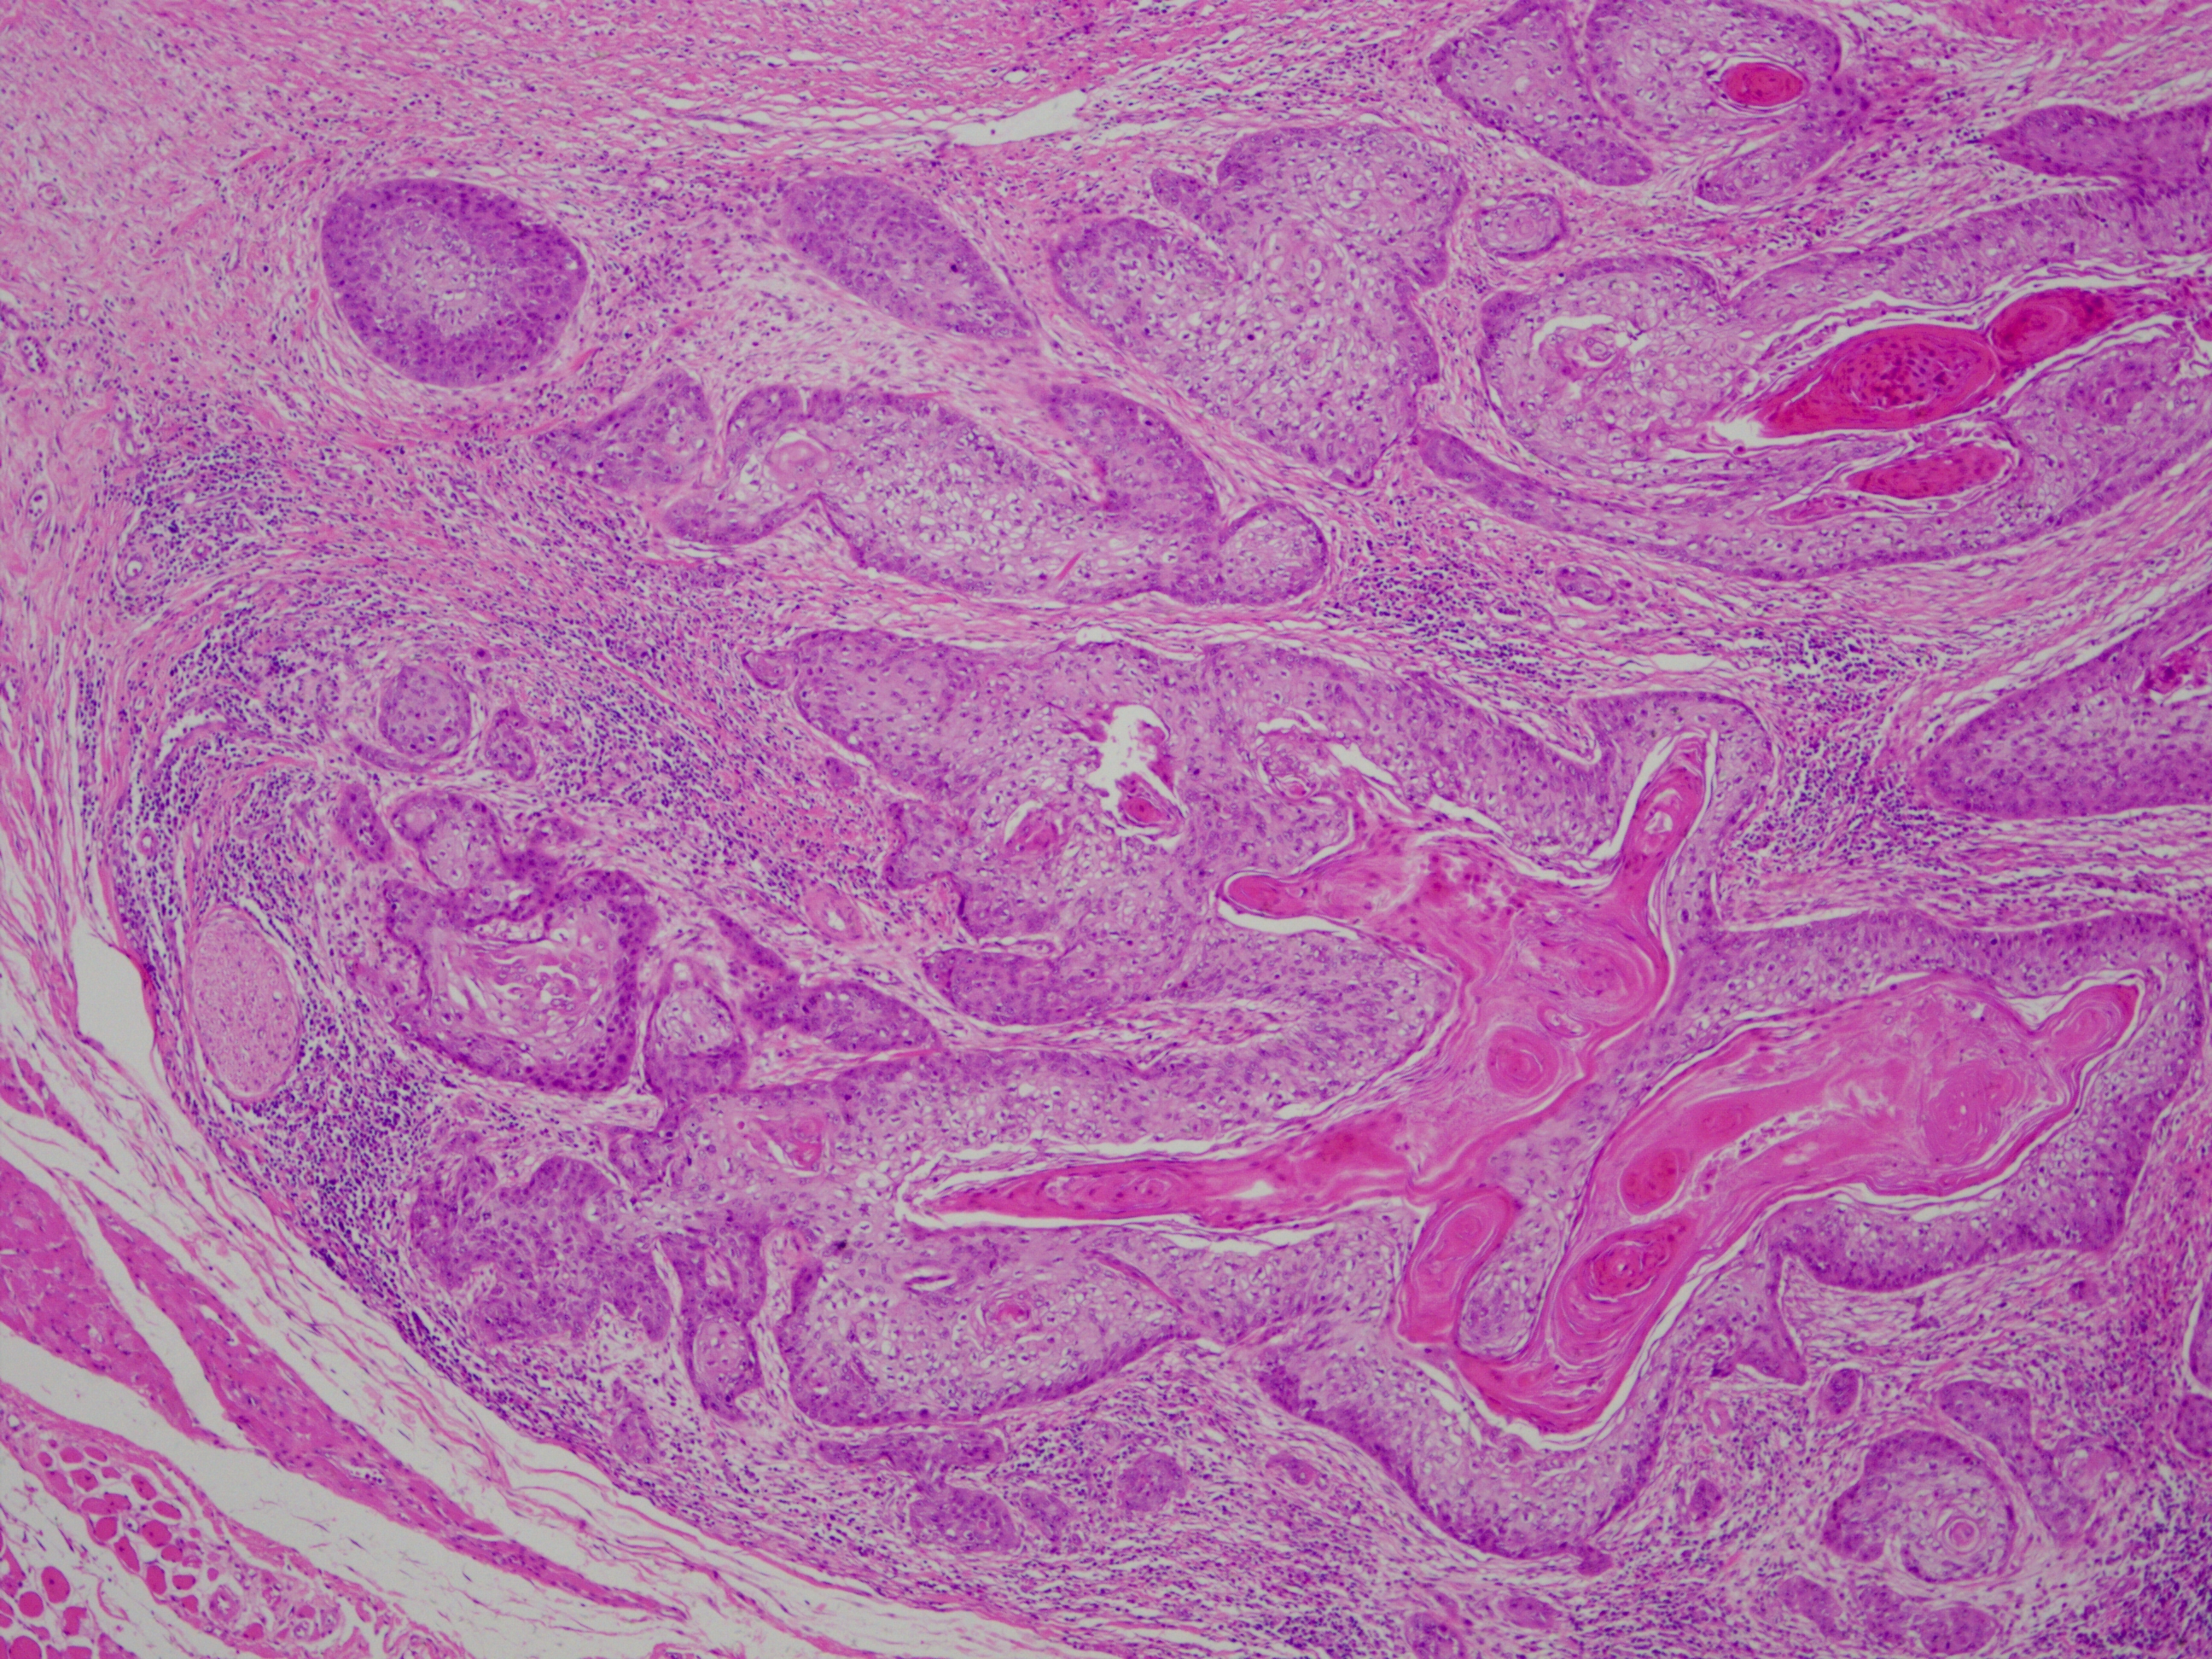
Figure 1. H&E, total magnification 40×.
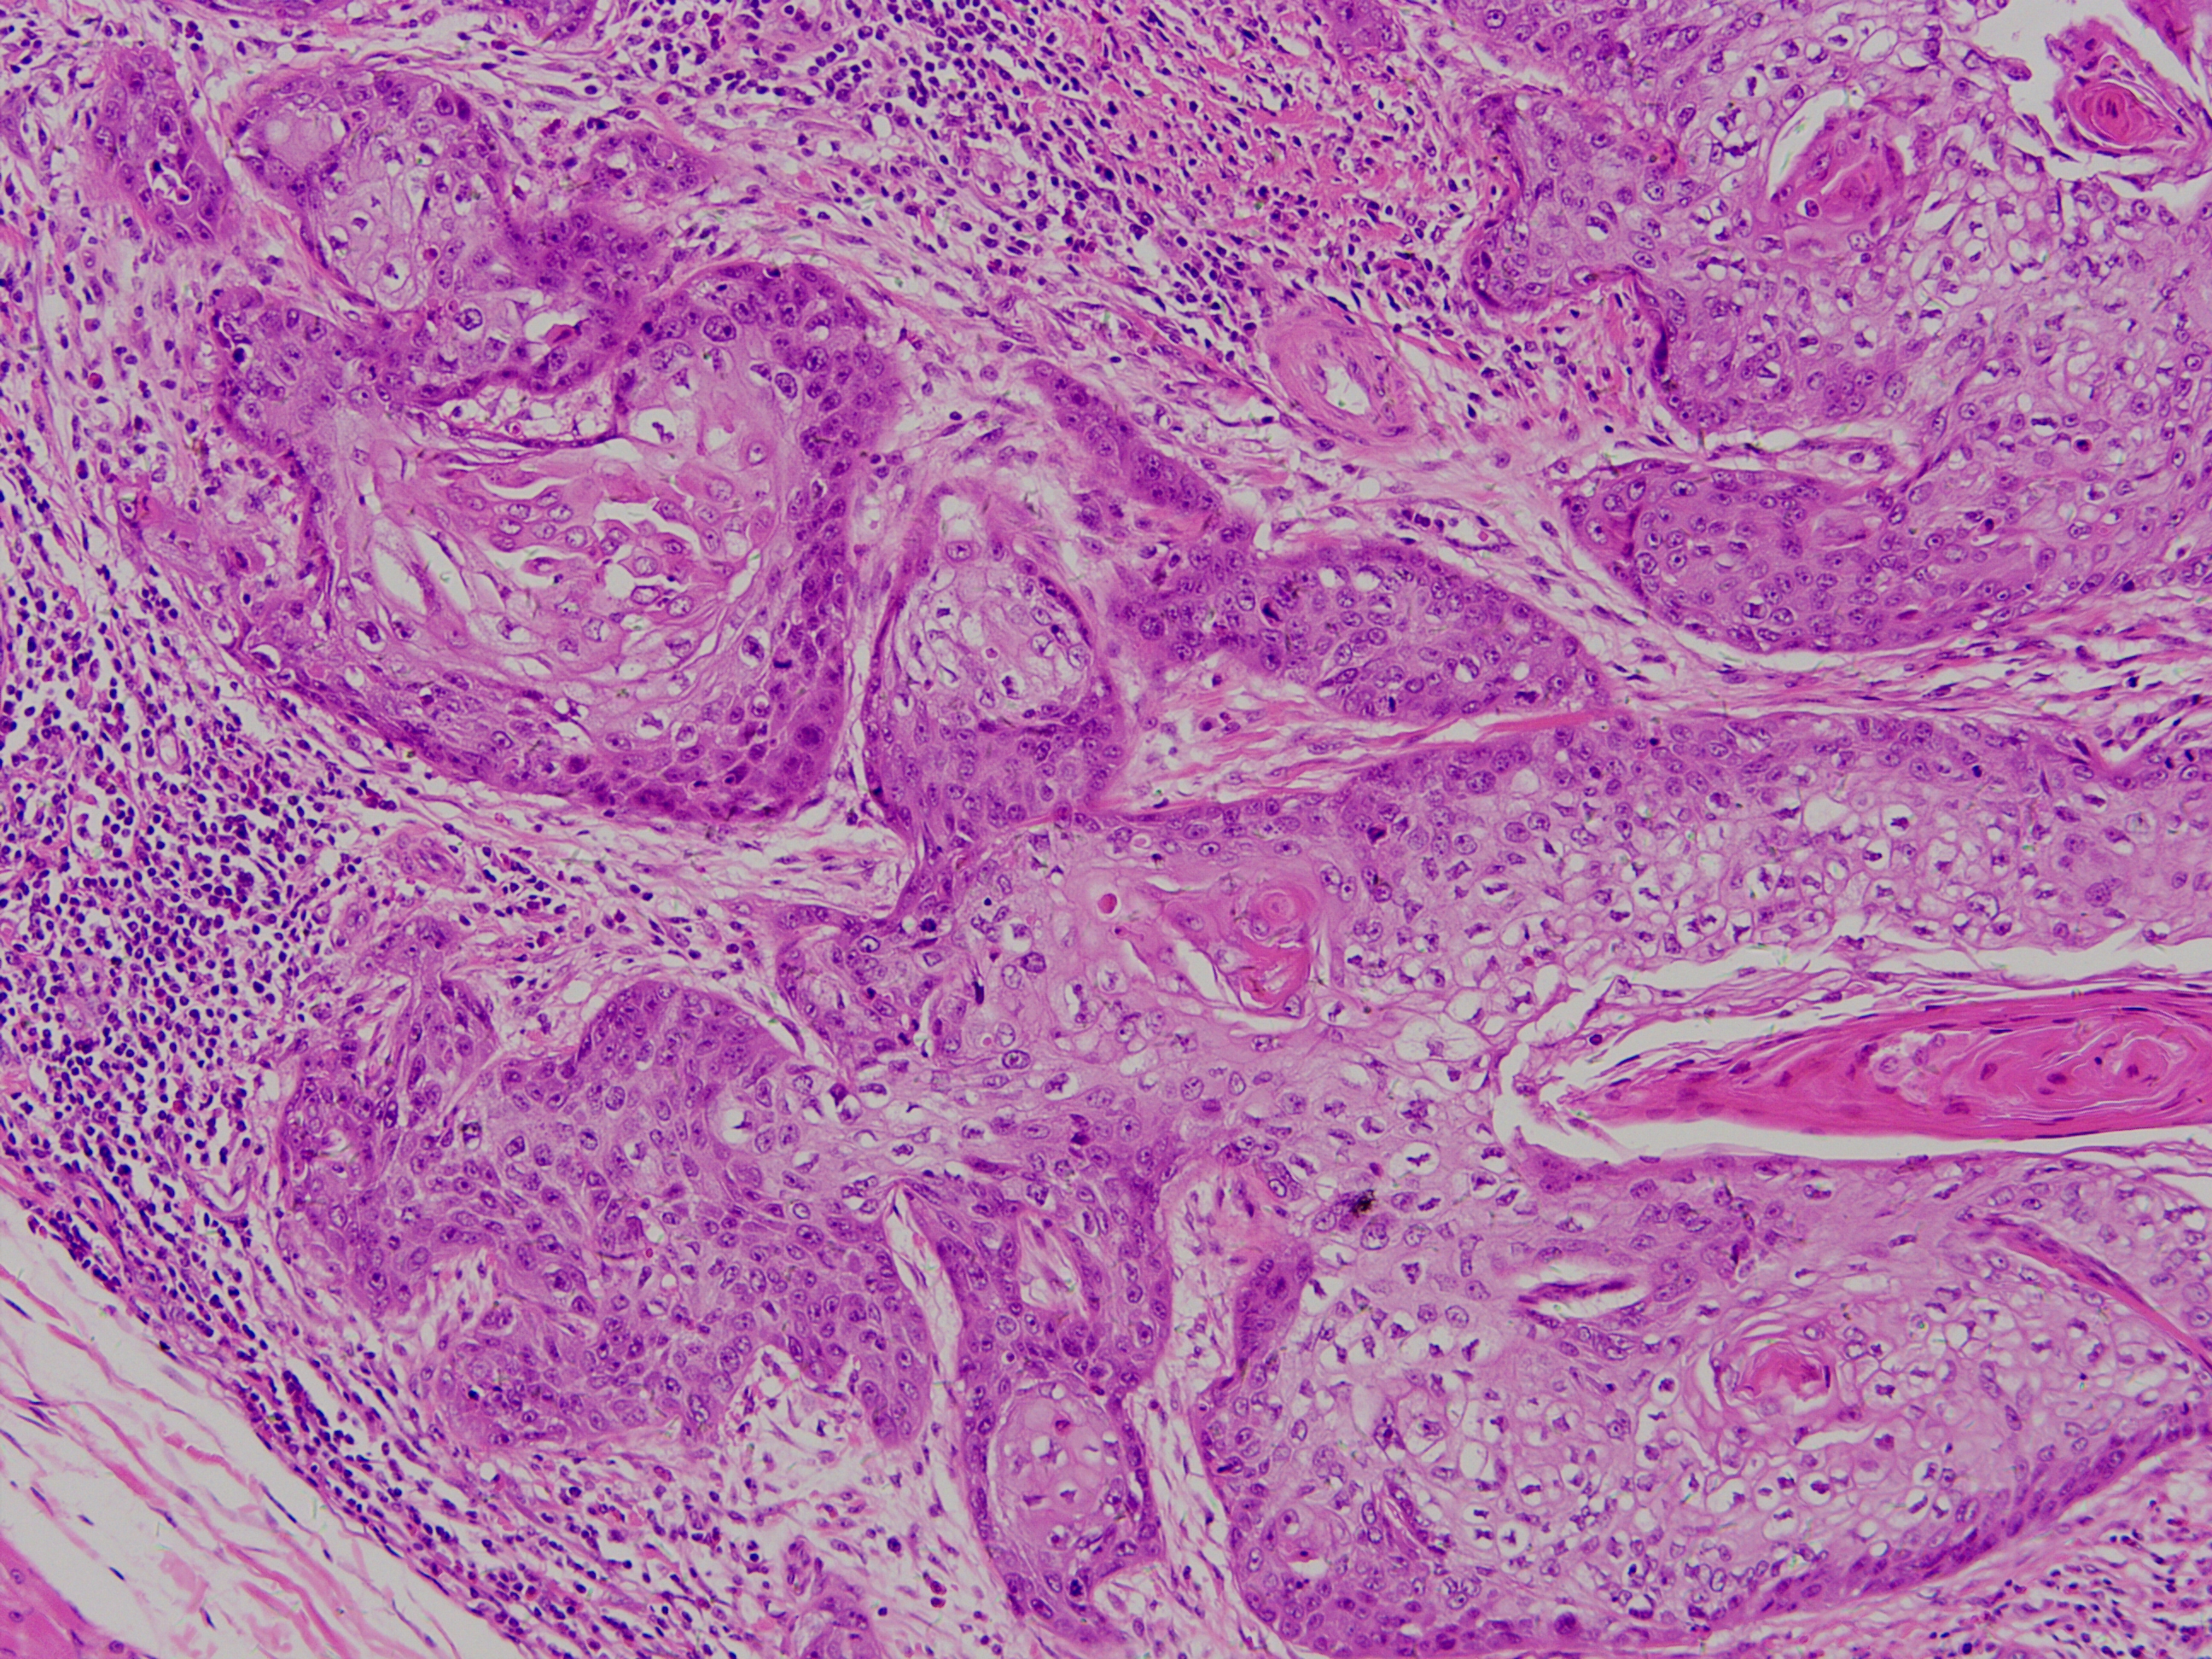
Figure 2. H&E, total magnification 100×.
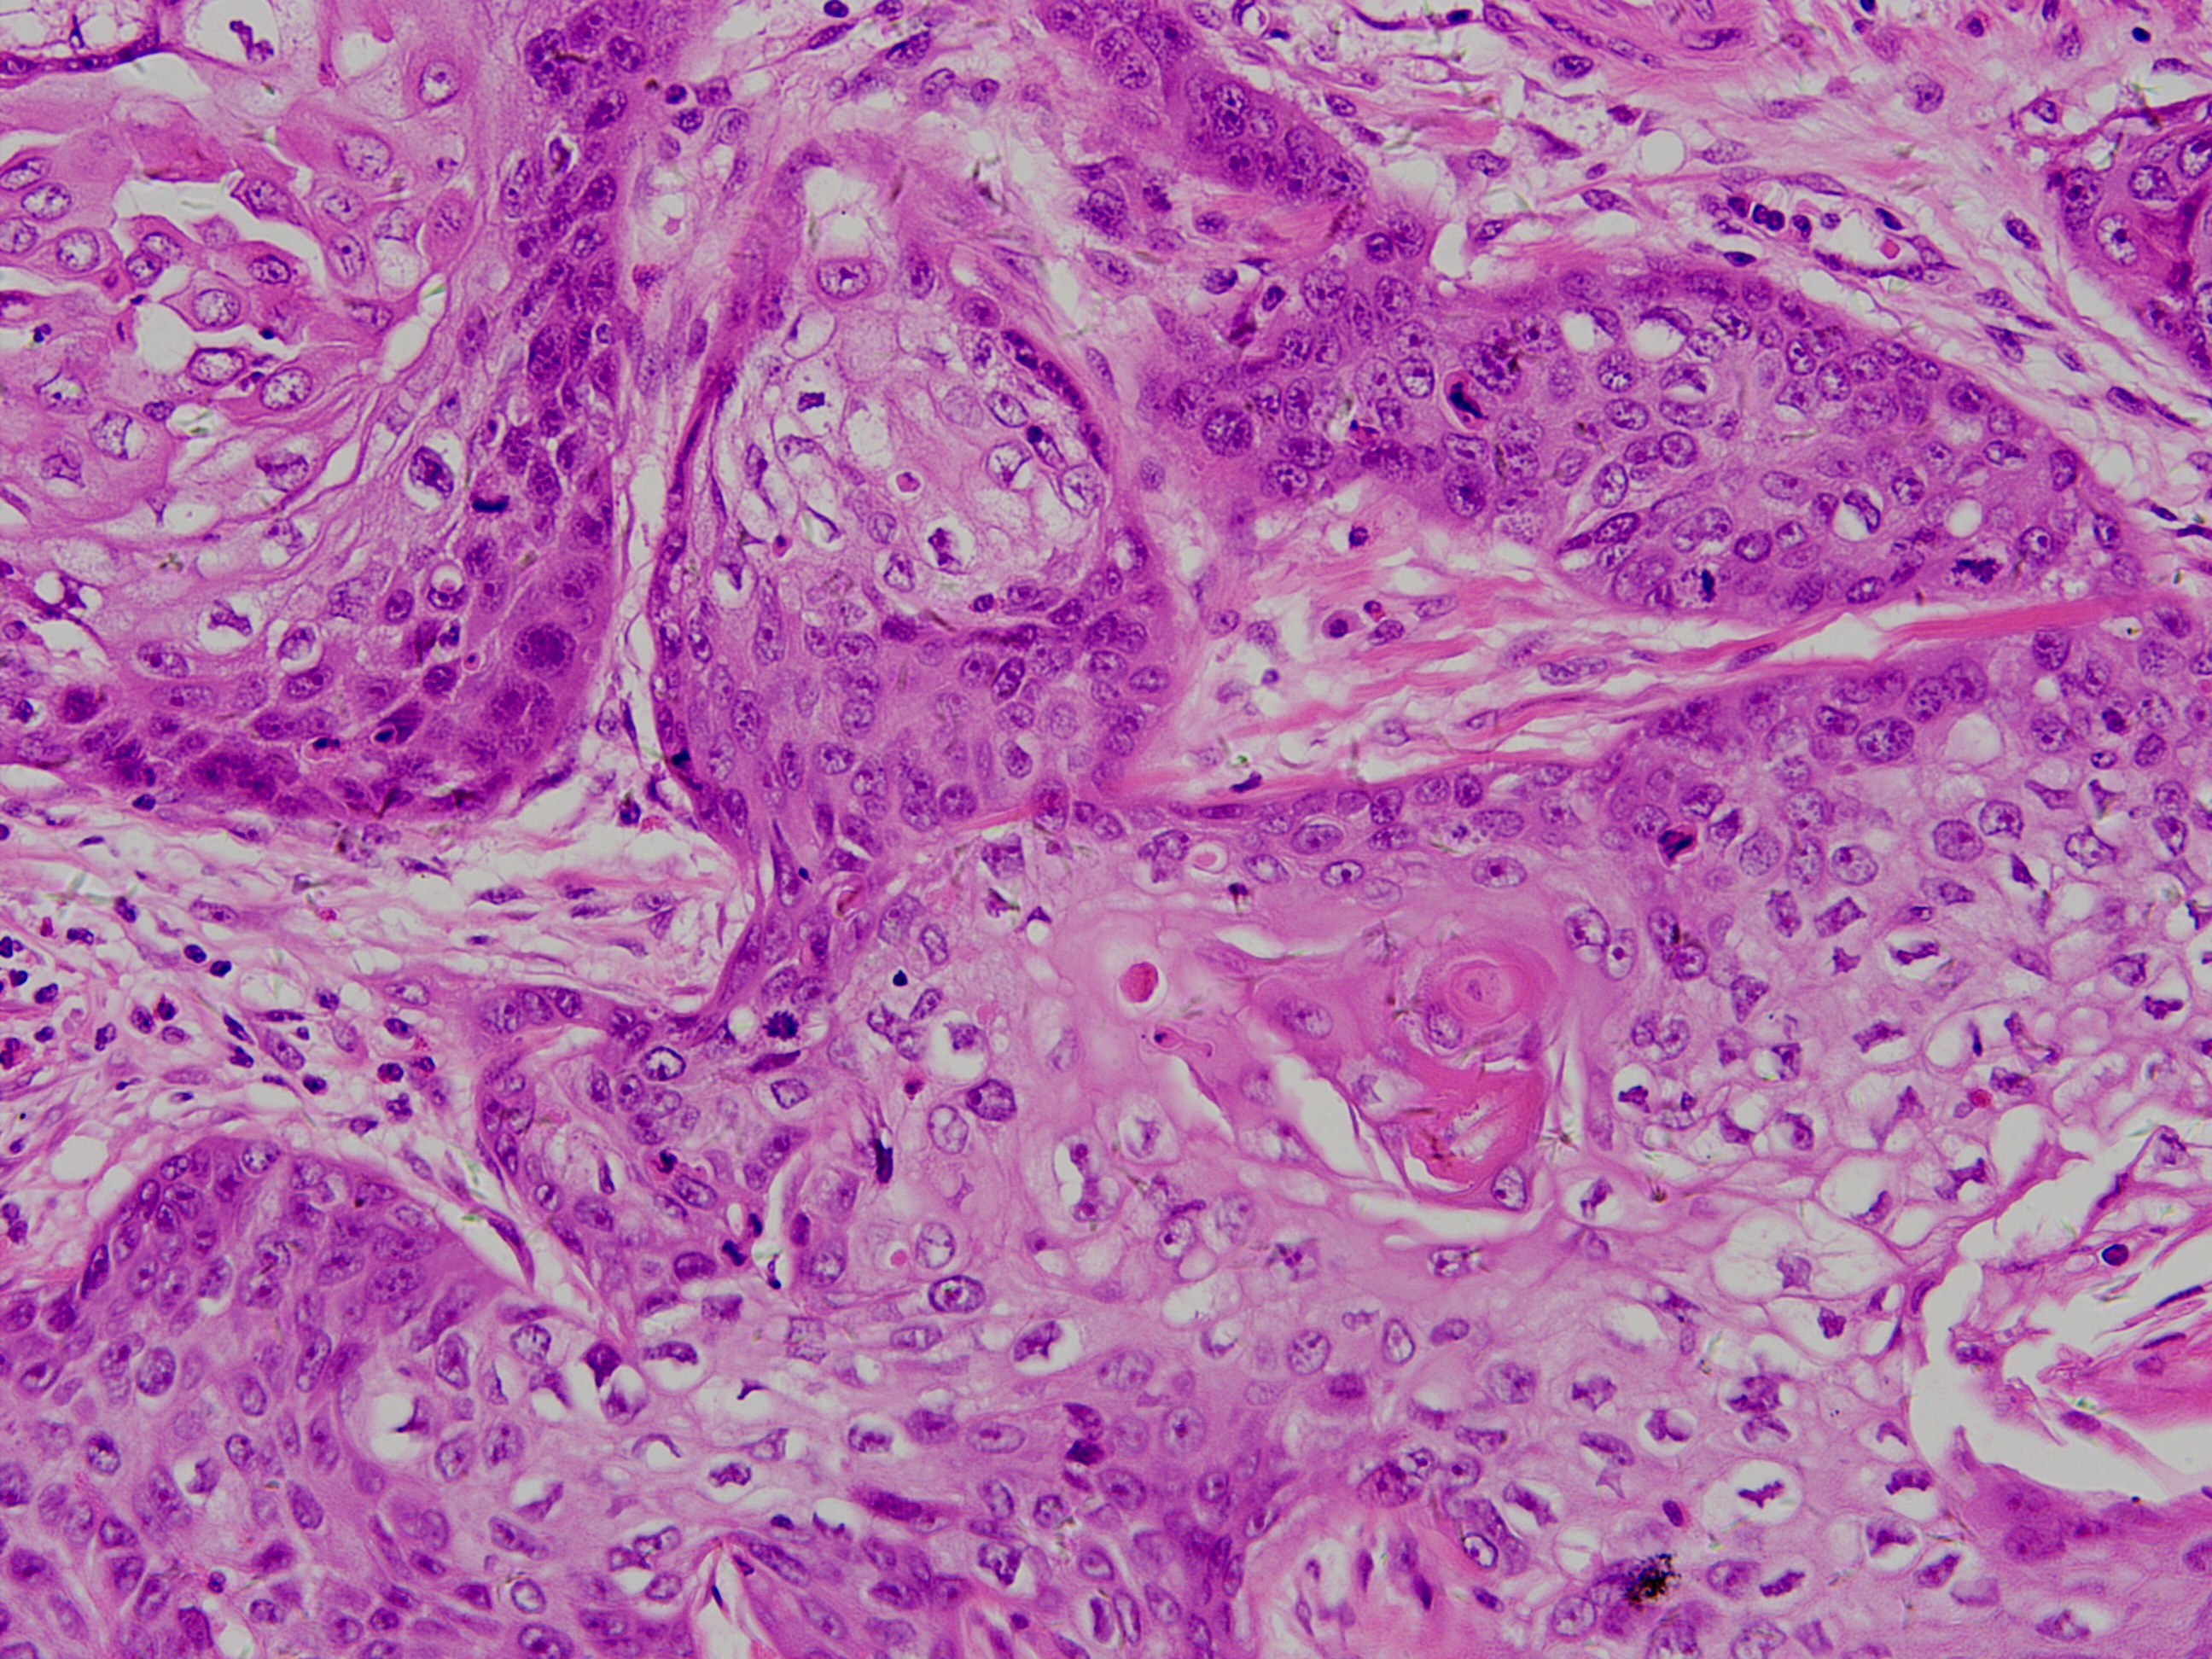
Figure 3. H&E, total magnification 200×.
Hematoxylin and eosin section from the gingiva or jaw, with the core of the tumor photographed through the microscope.
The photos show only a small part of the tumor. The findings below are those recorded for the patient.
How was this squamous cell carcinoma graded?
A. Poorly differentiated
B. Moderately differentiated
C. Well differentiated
Moderately differentiated (option B).
The patient's record lists metastasis to head and neck lymph nodes. No evidence of vascular invasion or perineural invasion is recorded. The resection margin was recorded as clear of tumor.